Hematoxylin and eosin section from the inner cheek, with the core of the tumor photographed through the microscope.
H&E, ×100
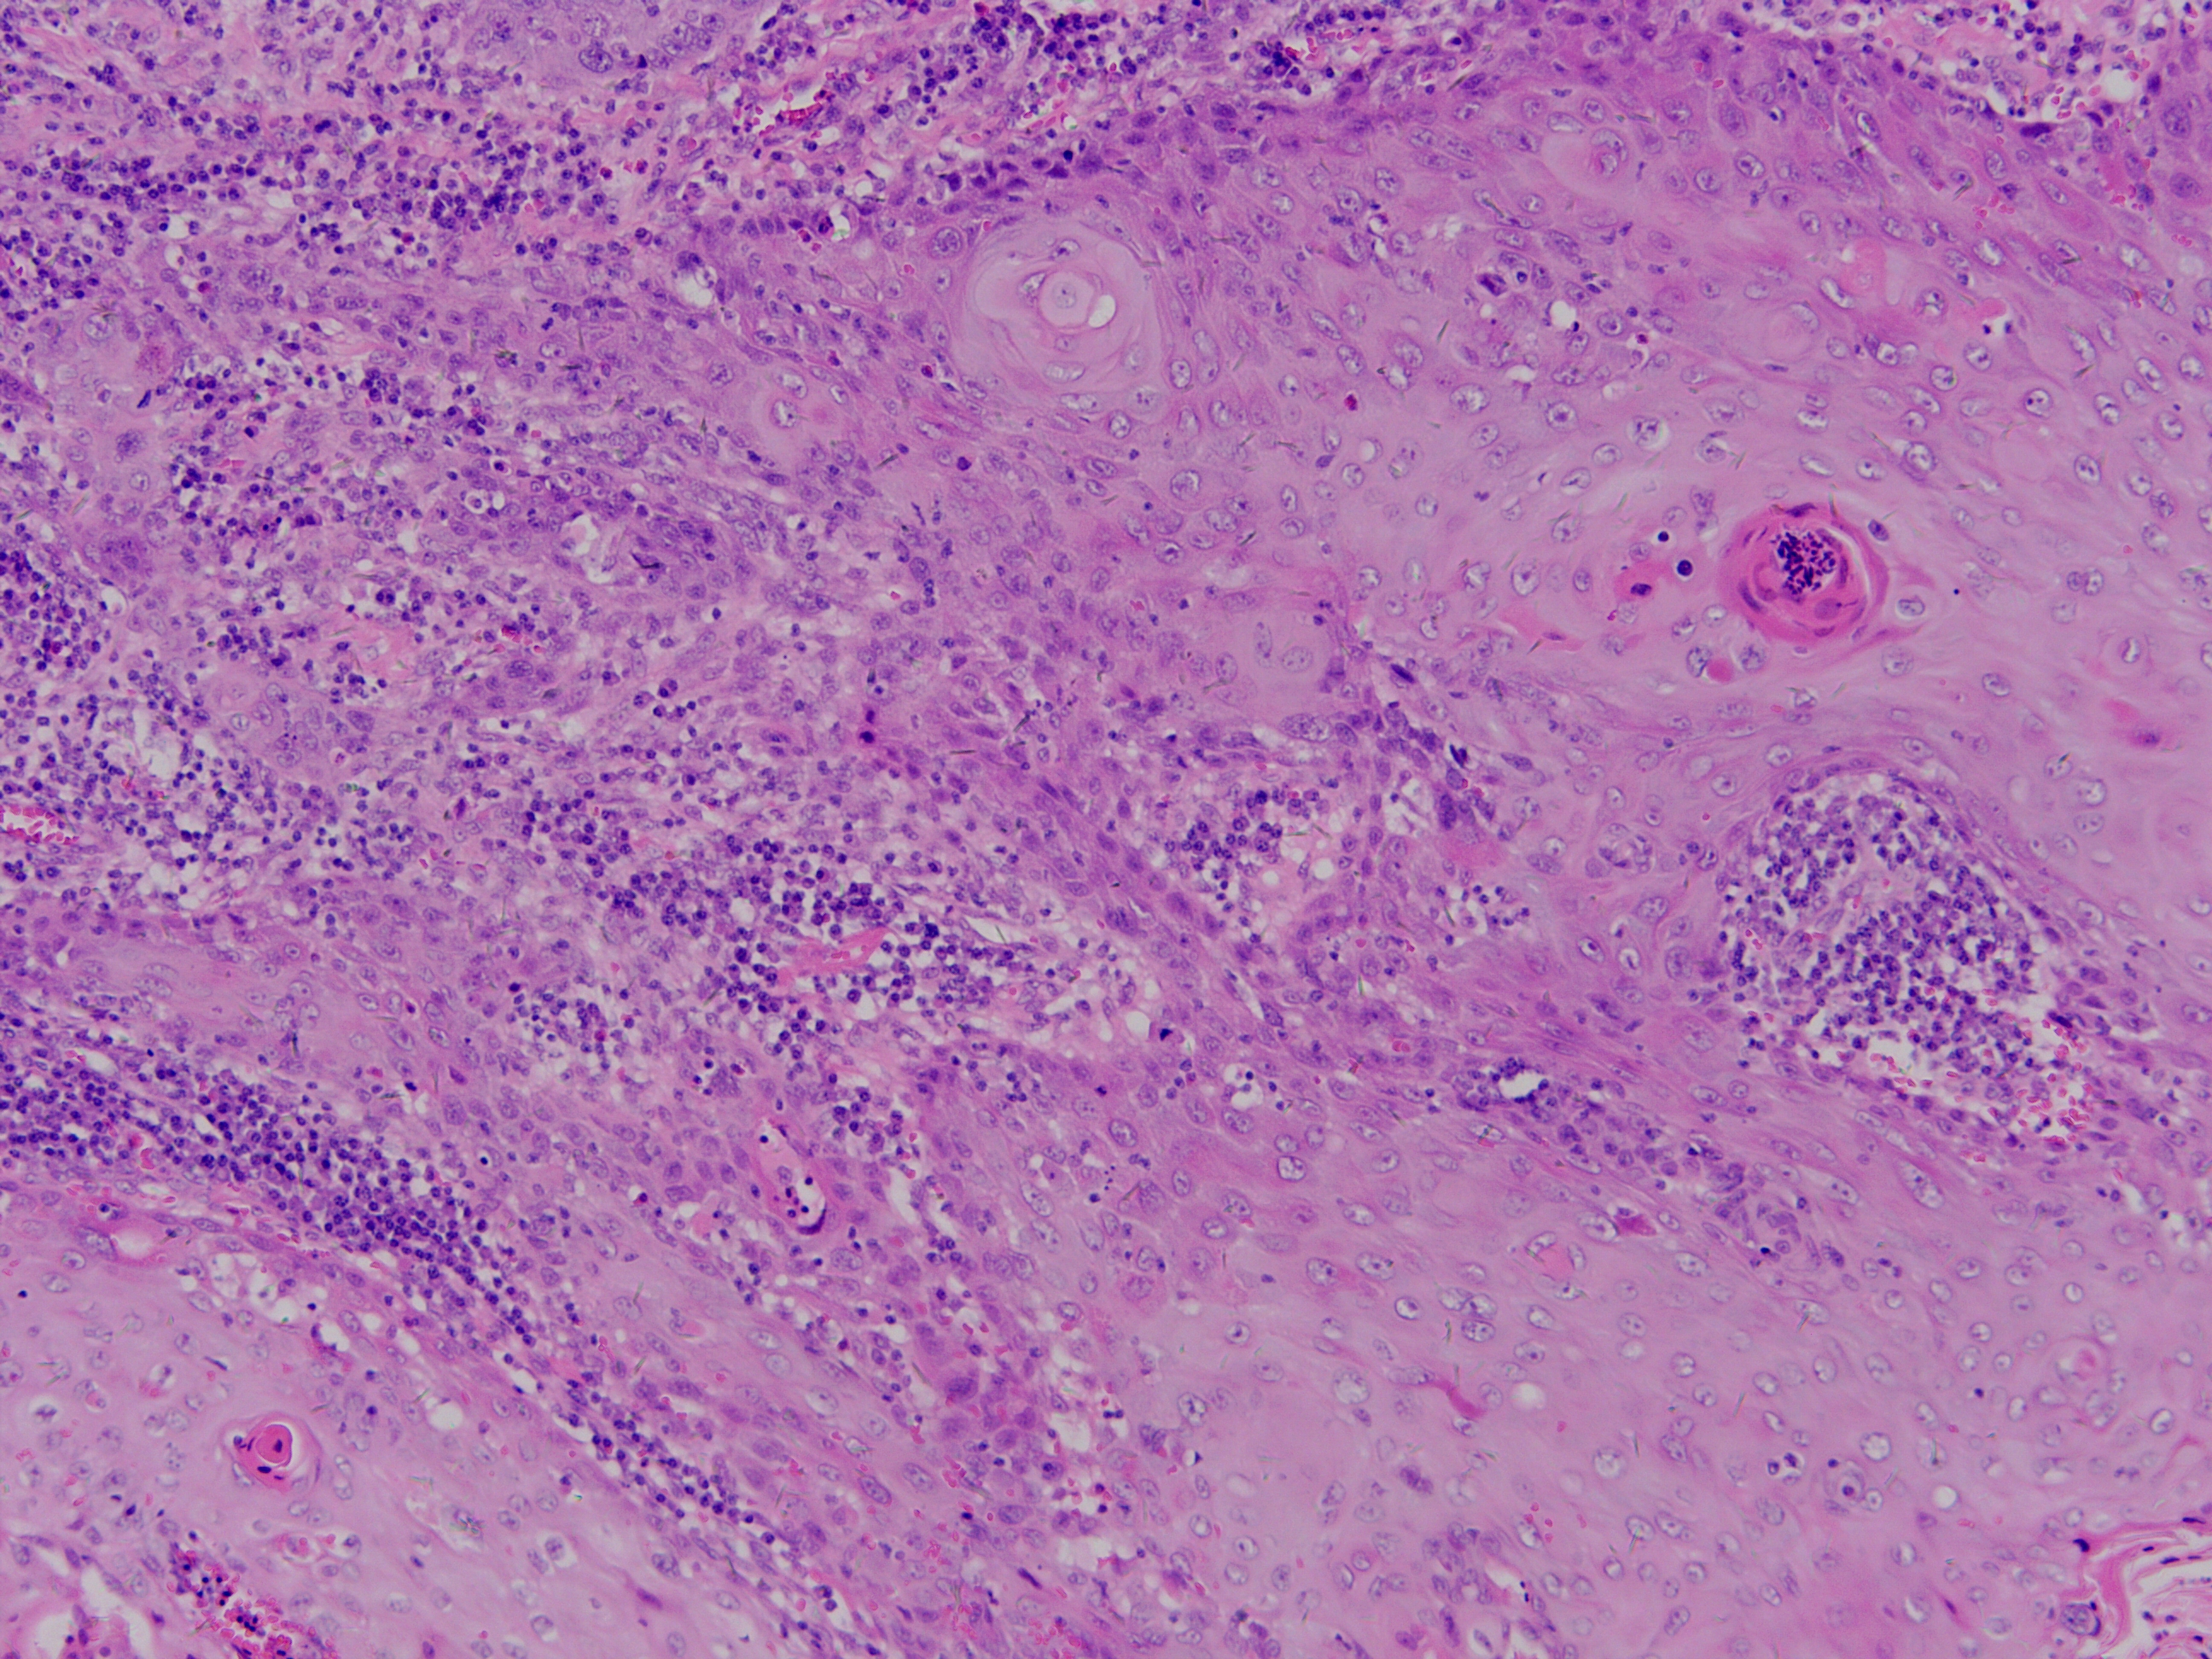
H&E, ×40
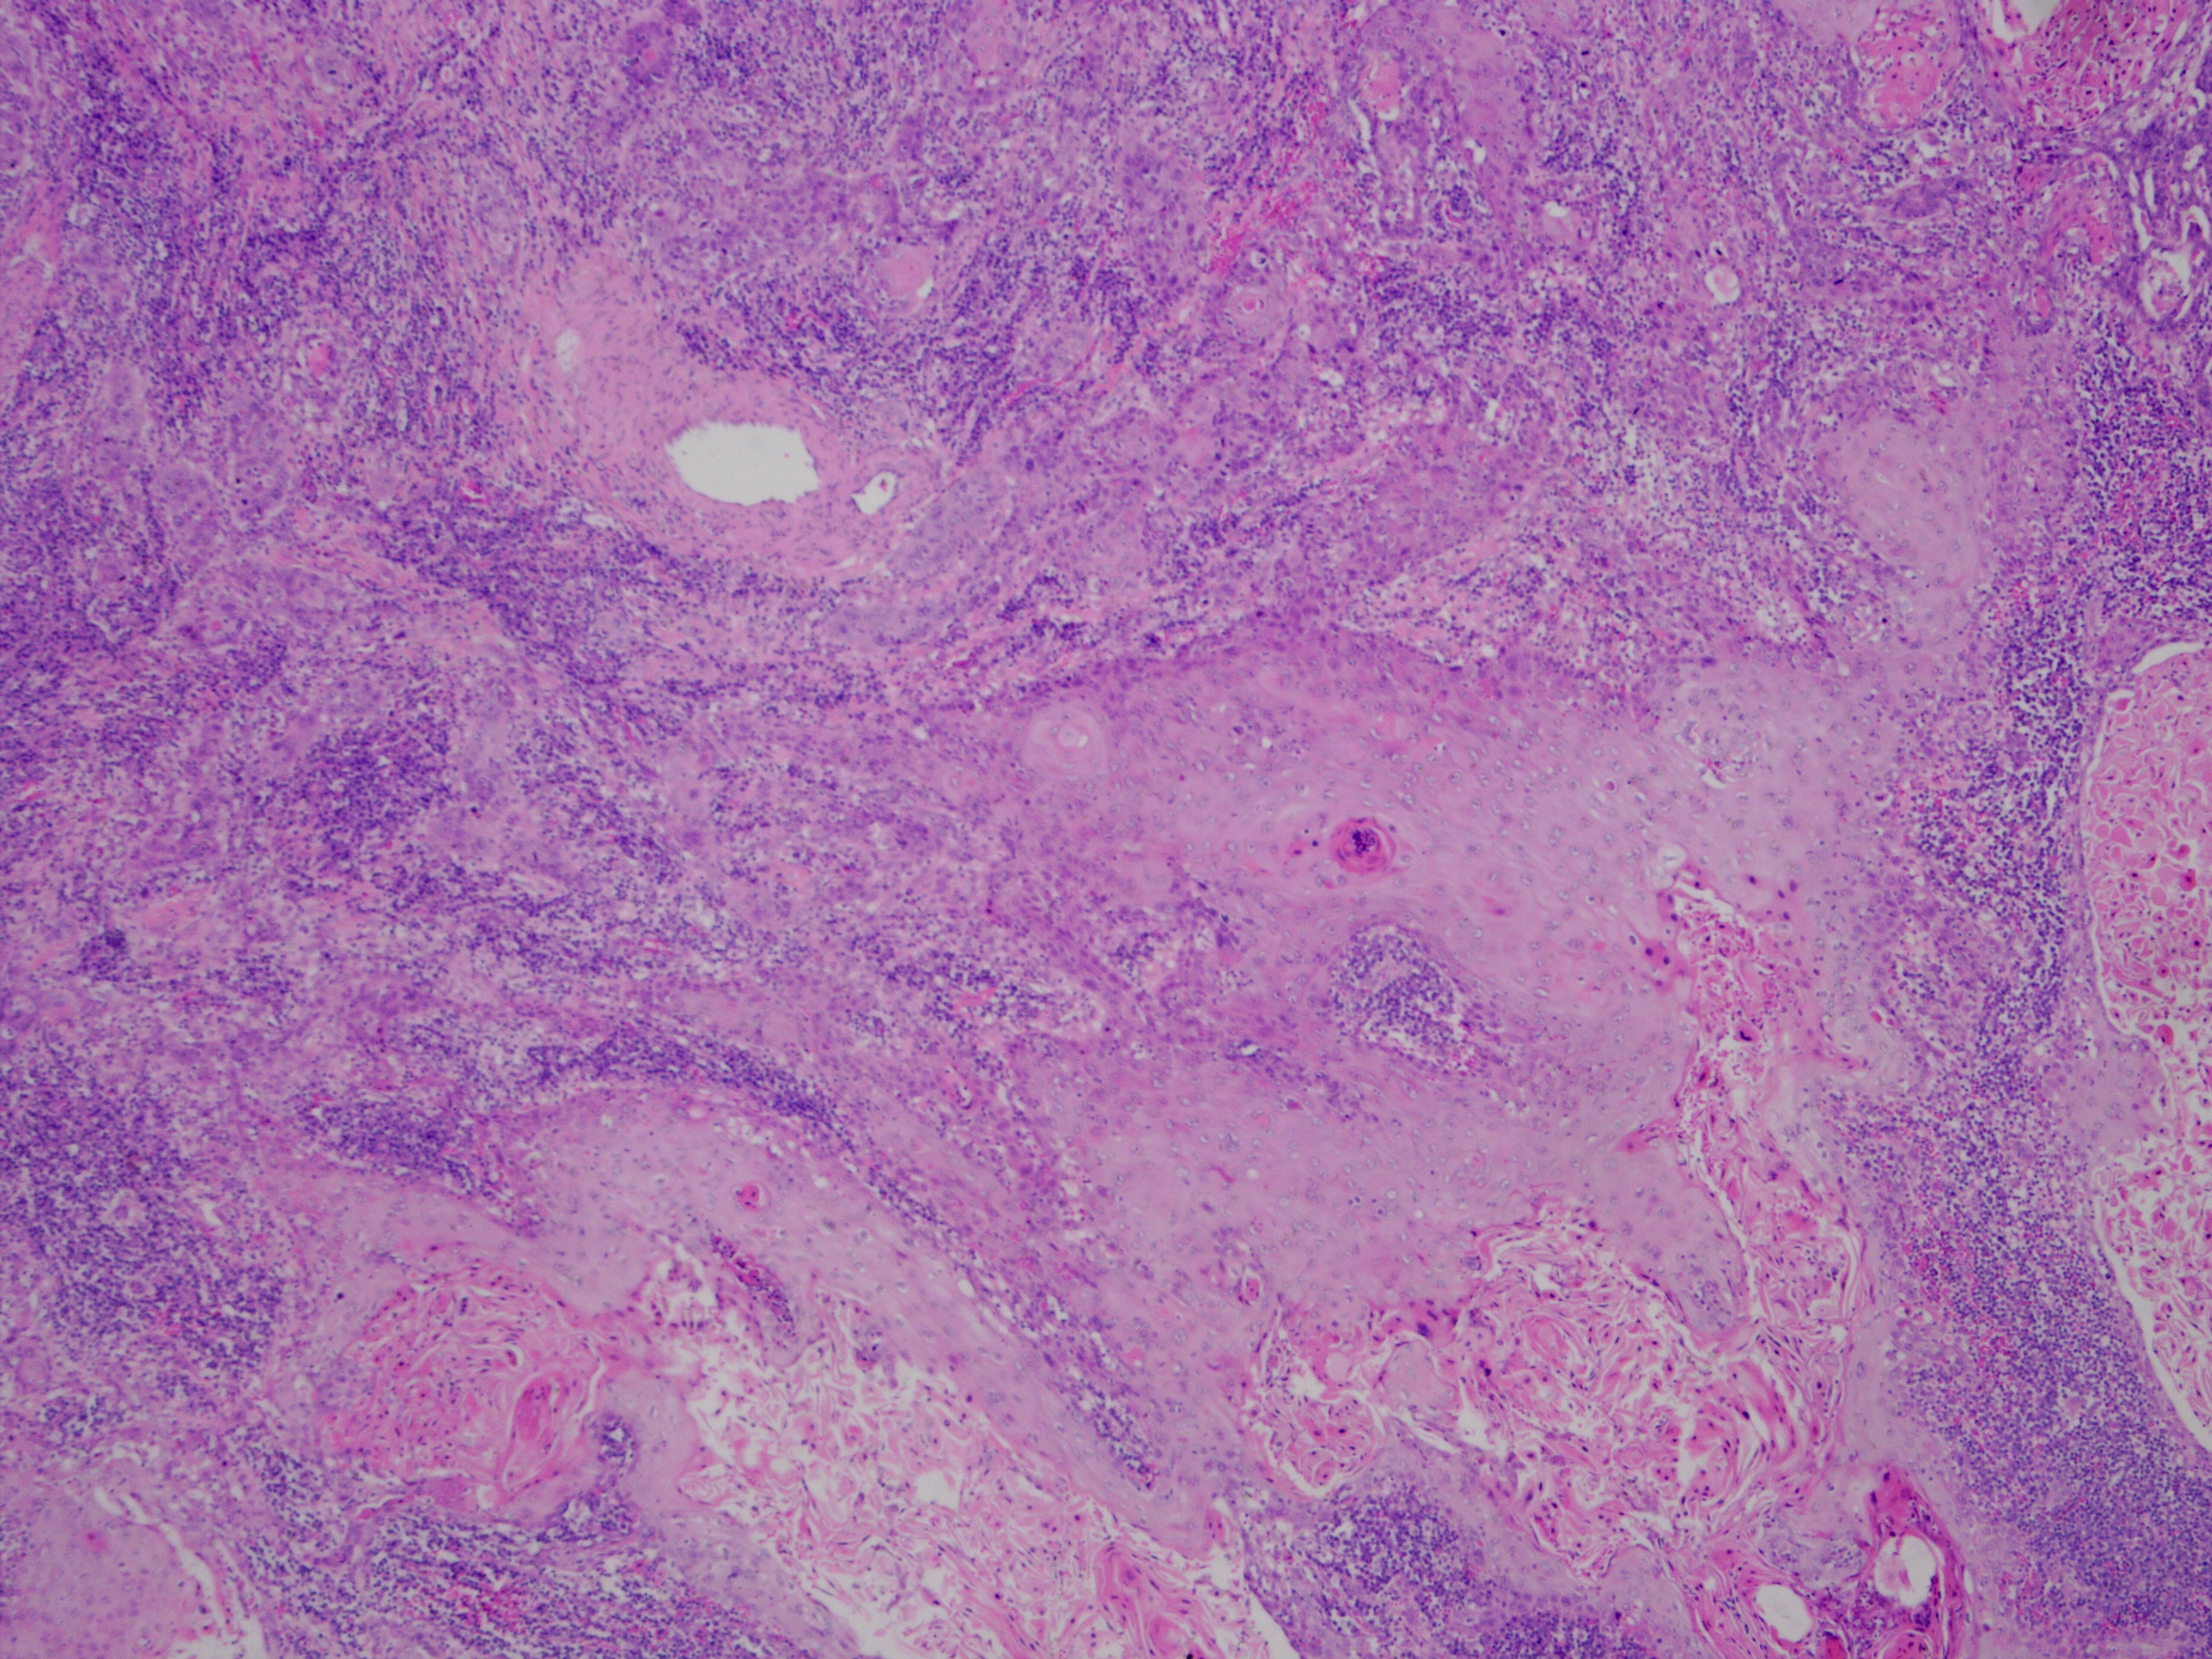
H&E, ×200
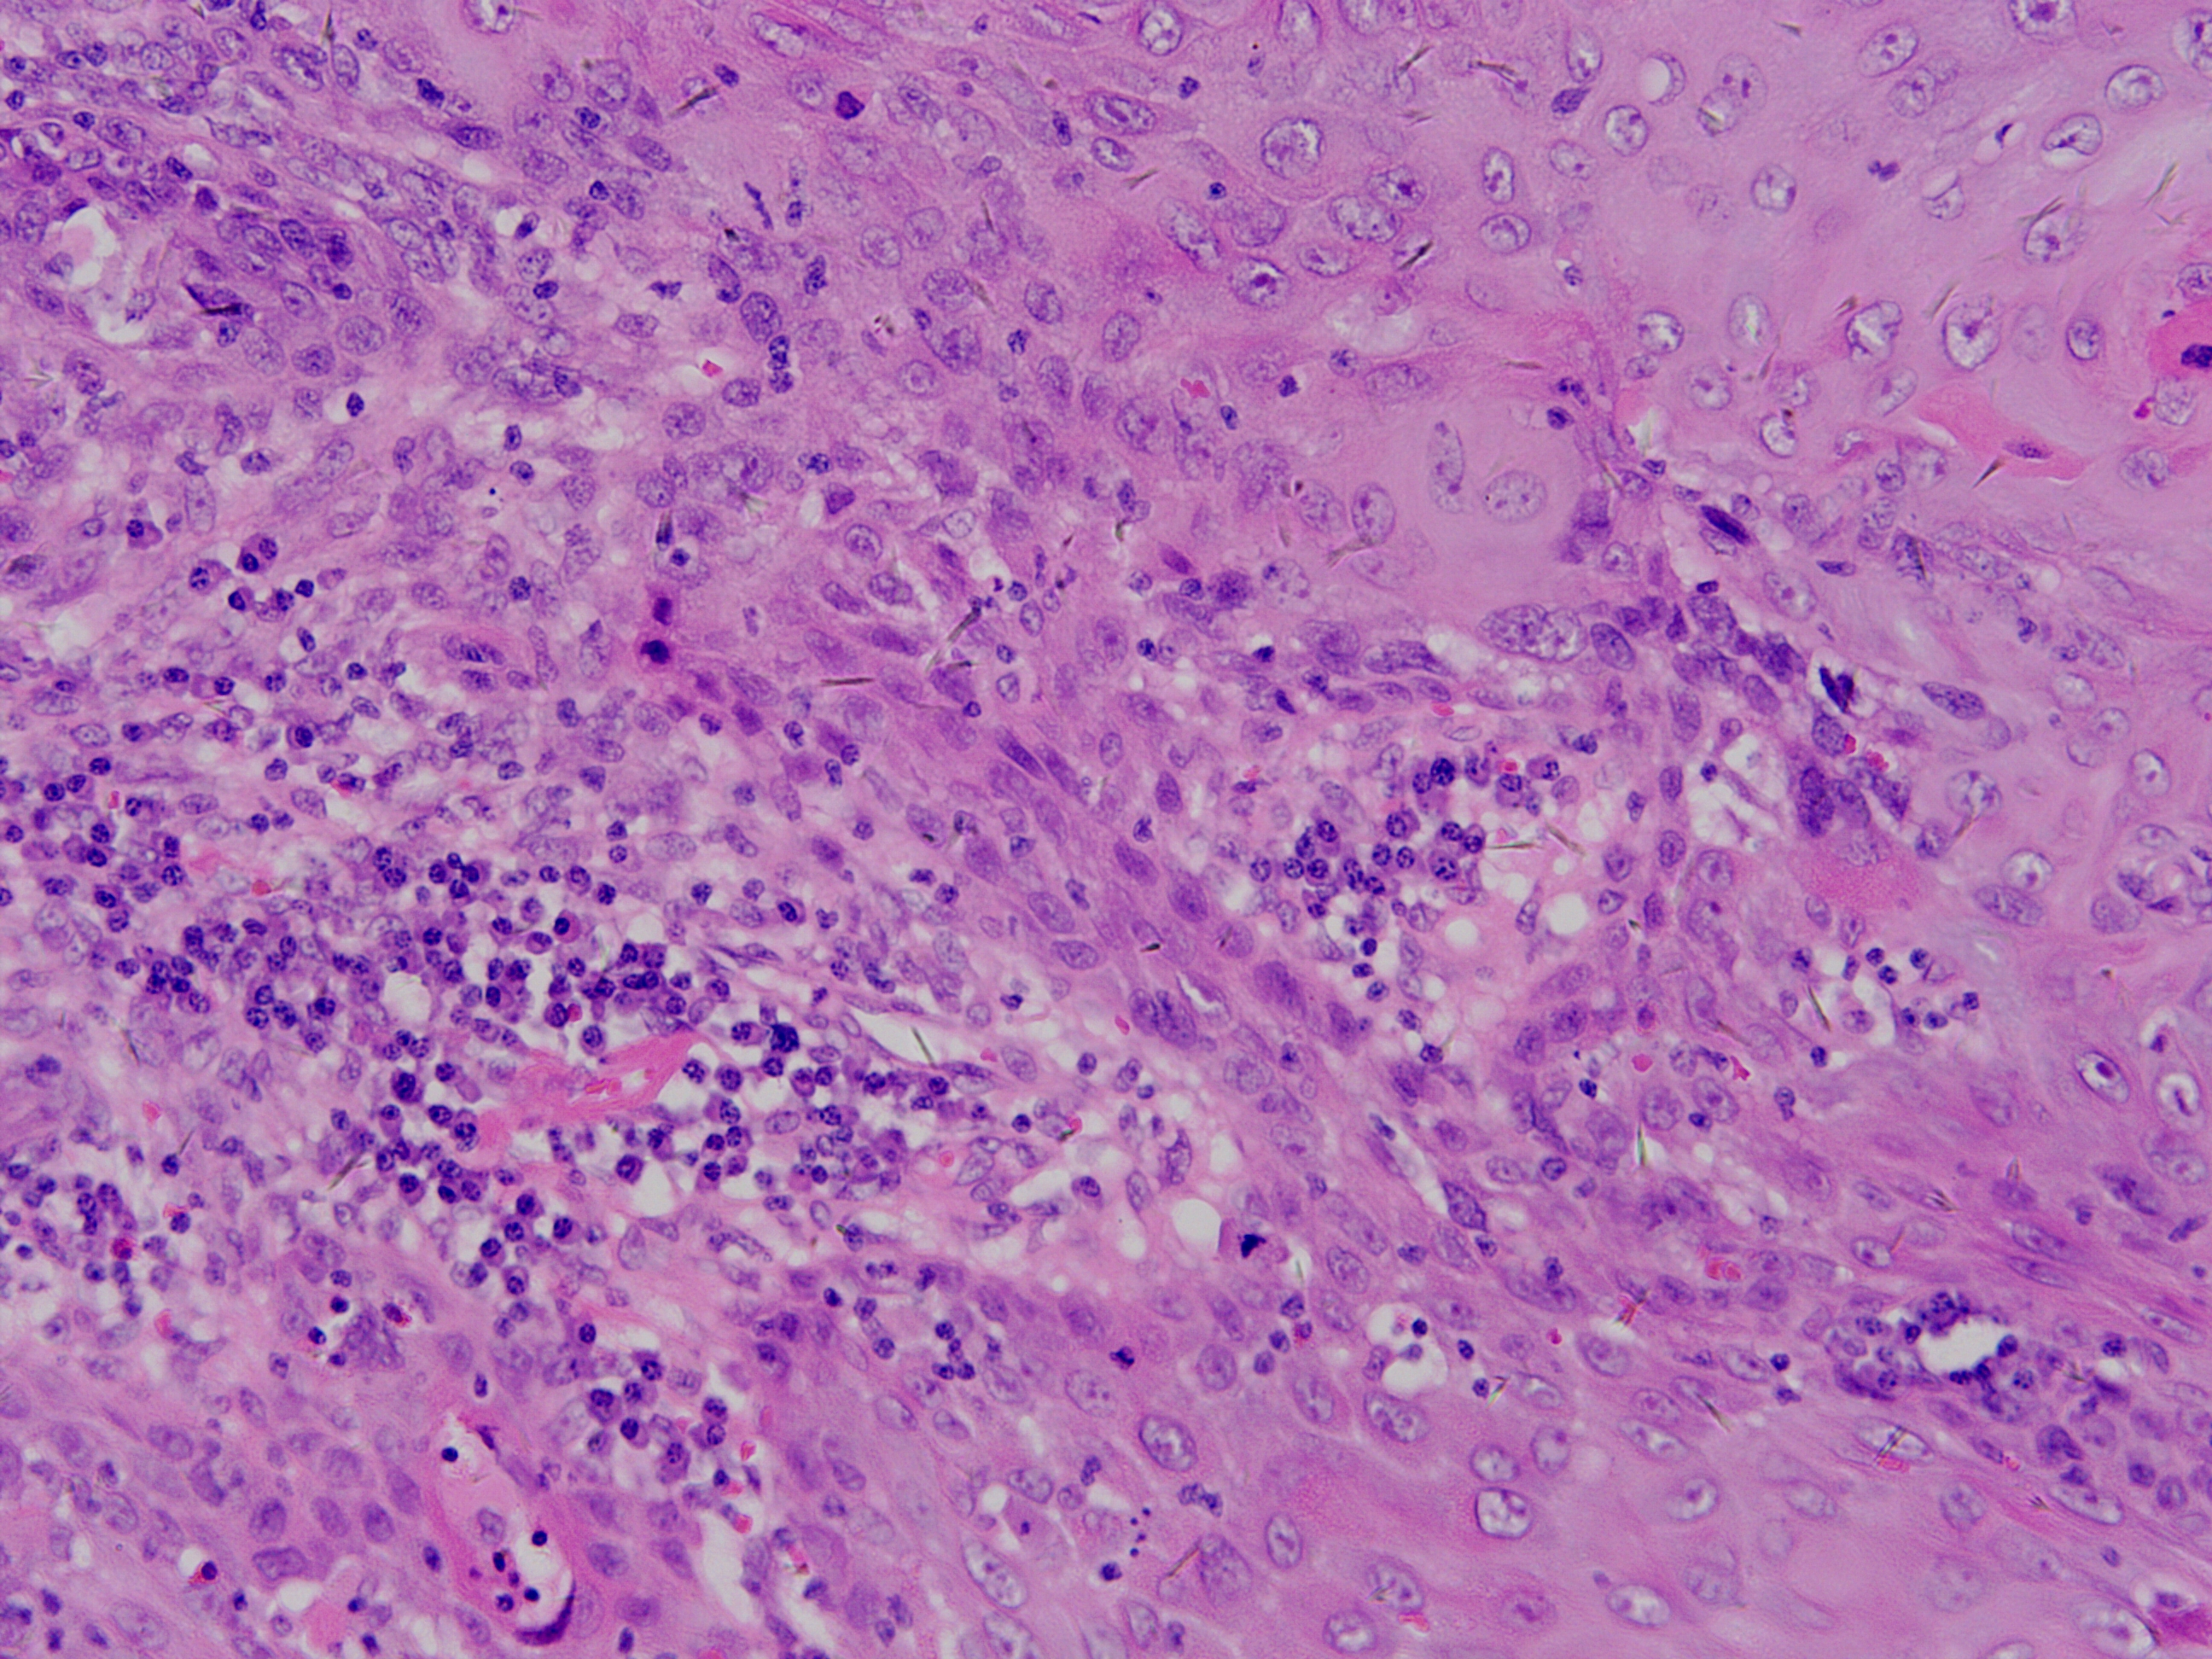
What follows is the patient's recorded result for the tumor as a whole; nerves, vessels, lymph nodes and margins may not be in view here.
{
  "diagnosis": "oral squamous cell carcinoma",
  "differentiation": "moderately differentiated",
  "recorded_in_chart": {
    "perineural_invasion": true,
    "vascular_invasion": false,
    "lymph_node_metastasis": true,
    "surgical_margin": "negative"
  }
}